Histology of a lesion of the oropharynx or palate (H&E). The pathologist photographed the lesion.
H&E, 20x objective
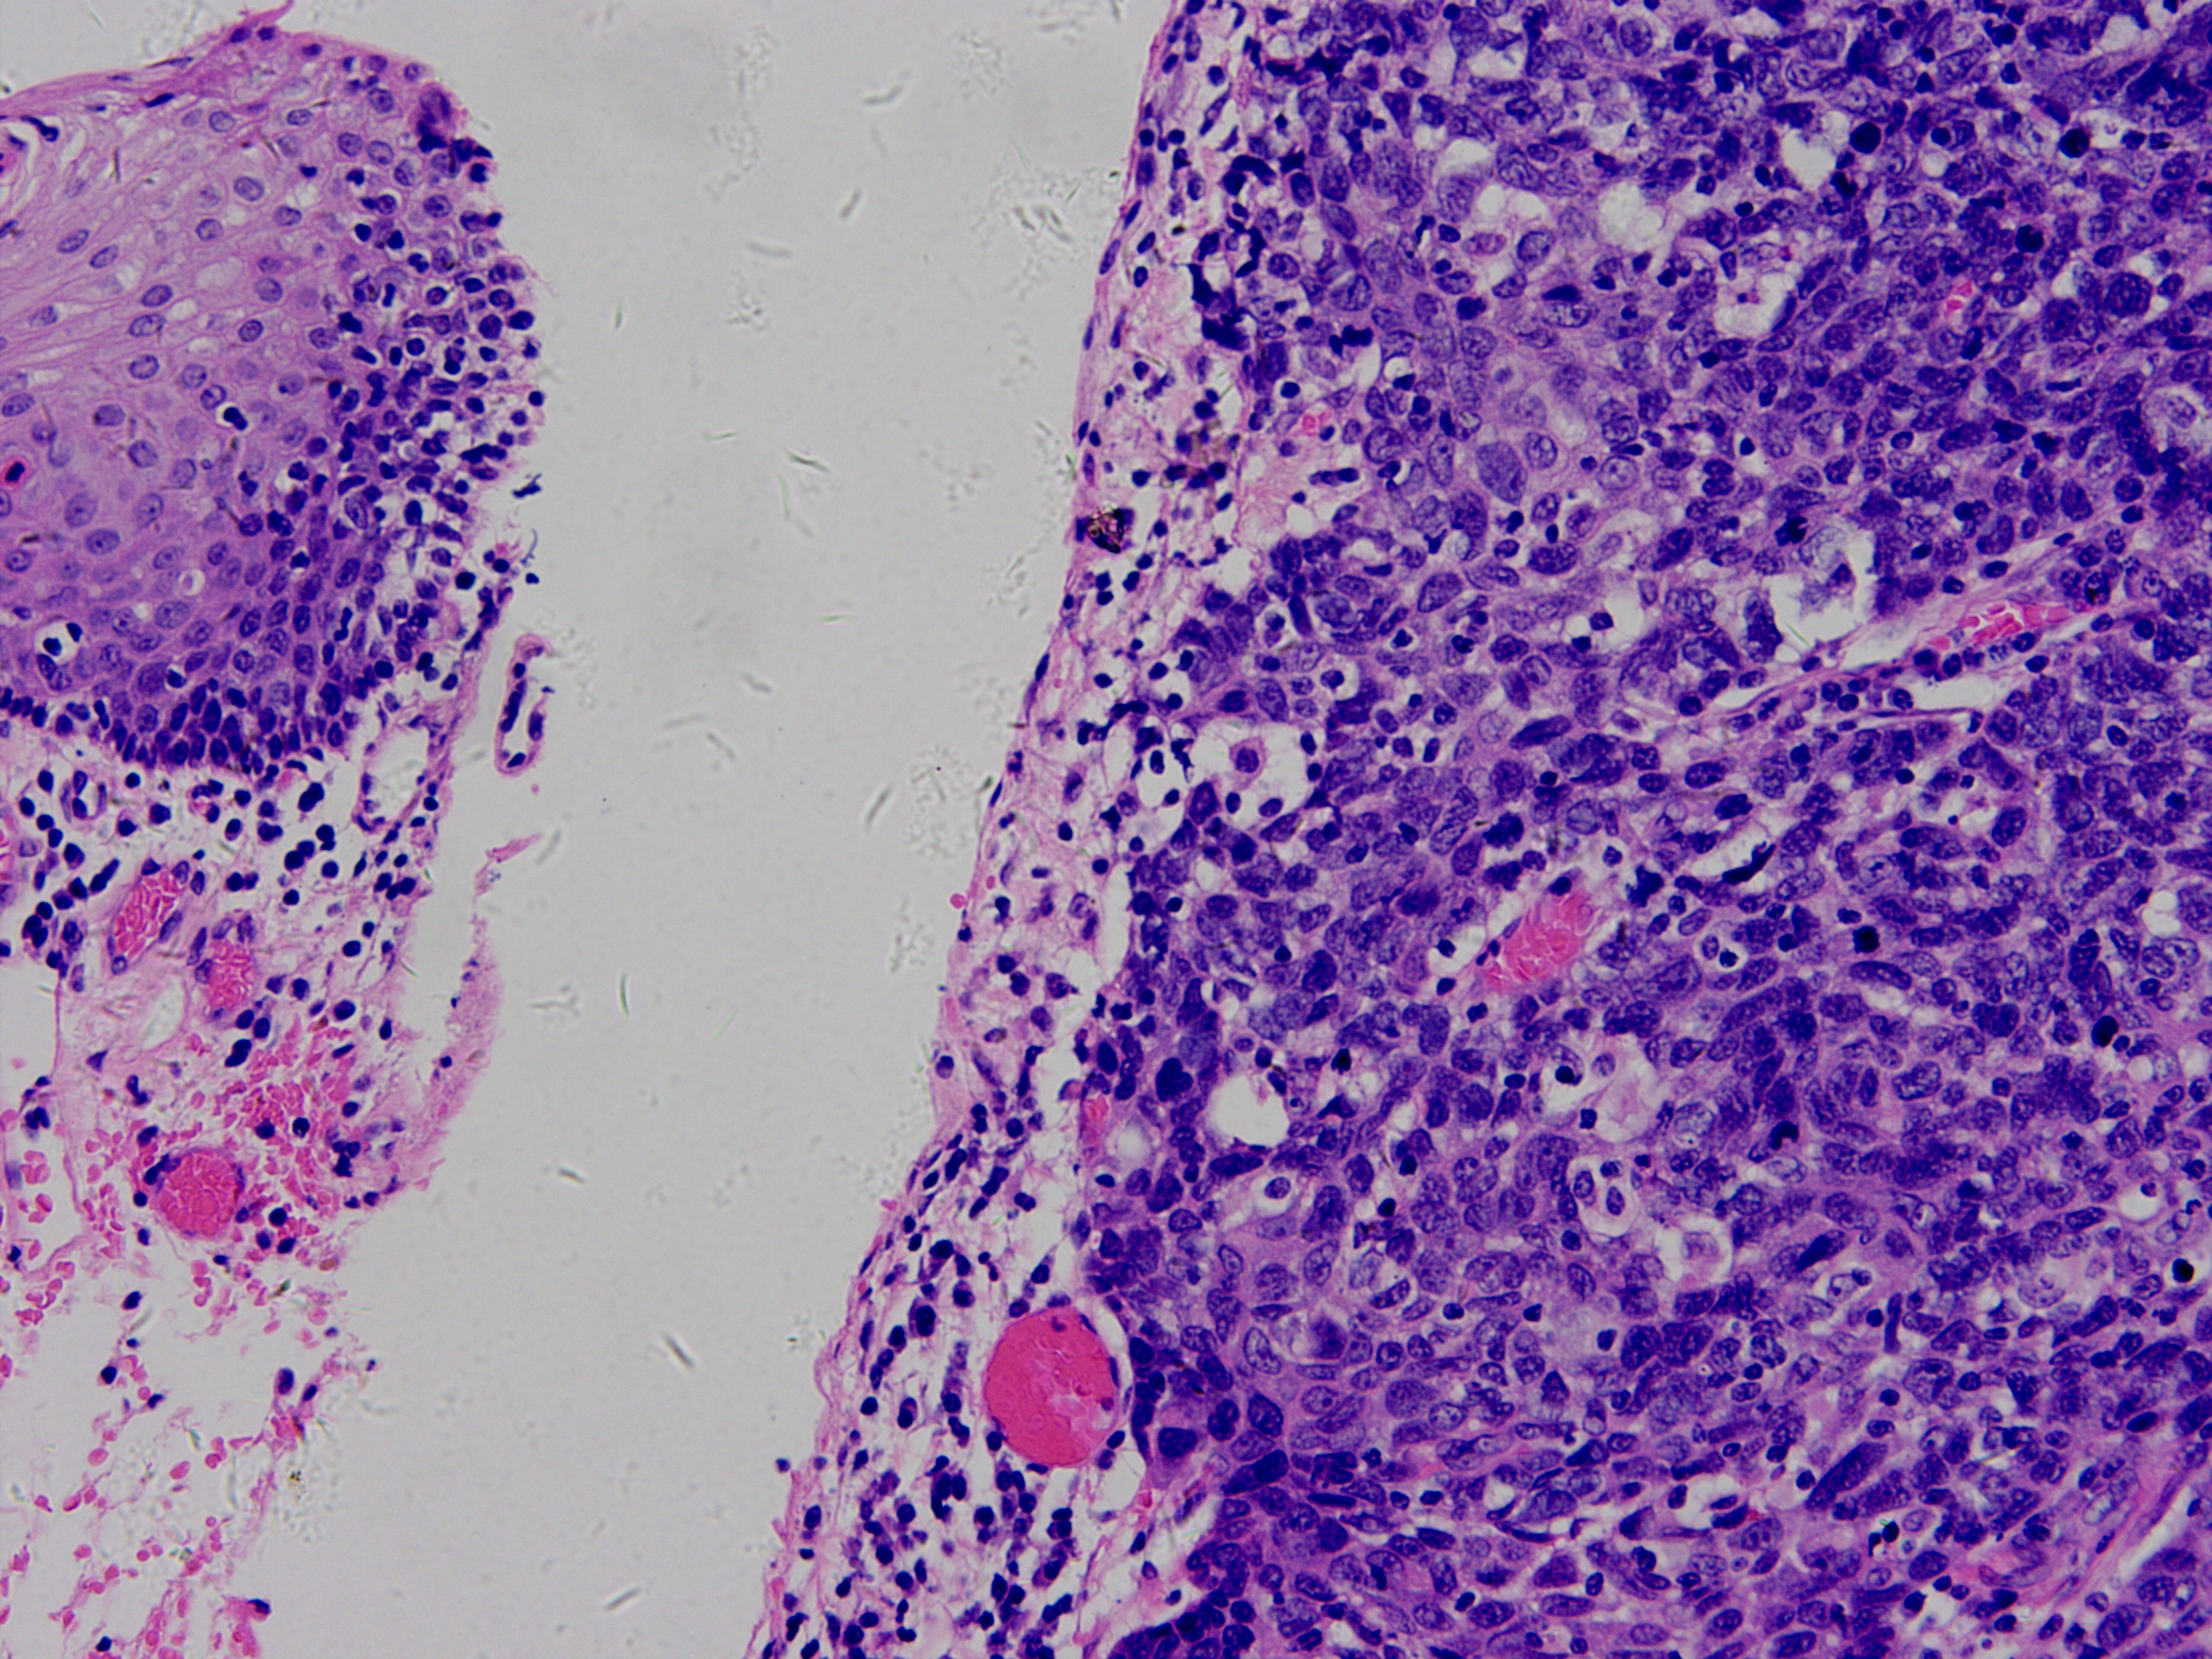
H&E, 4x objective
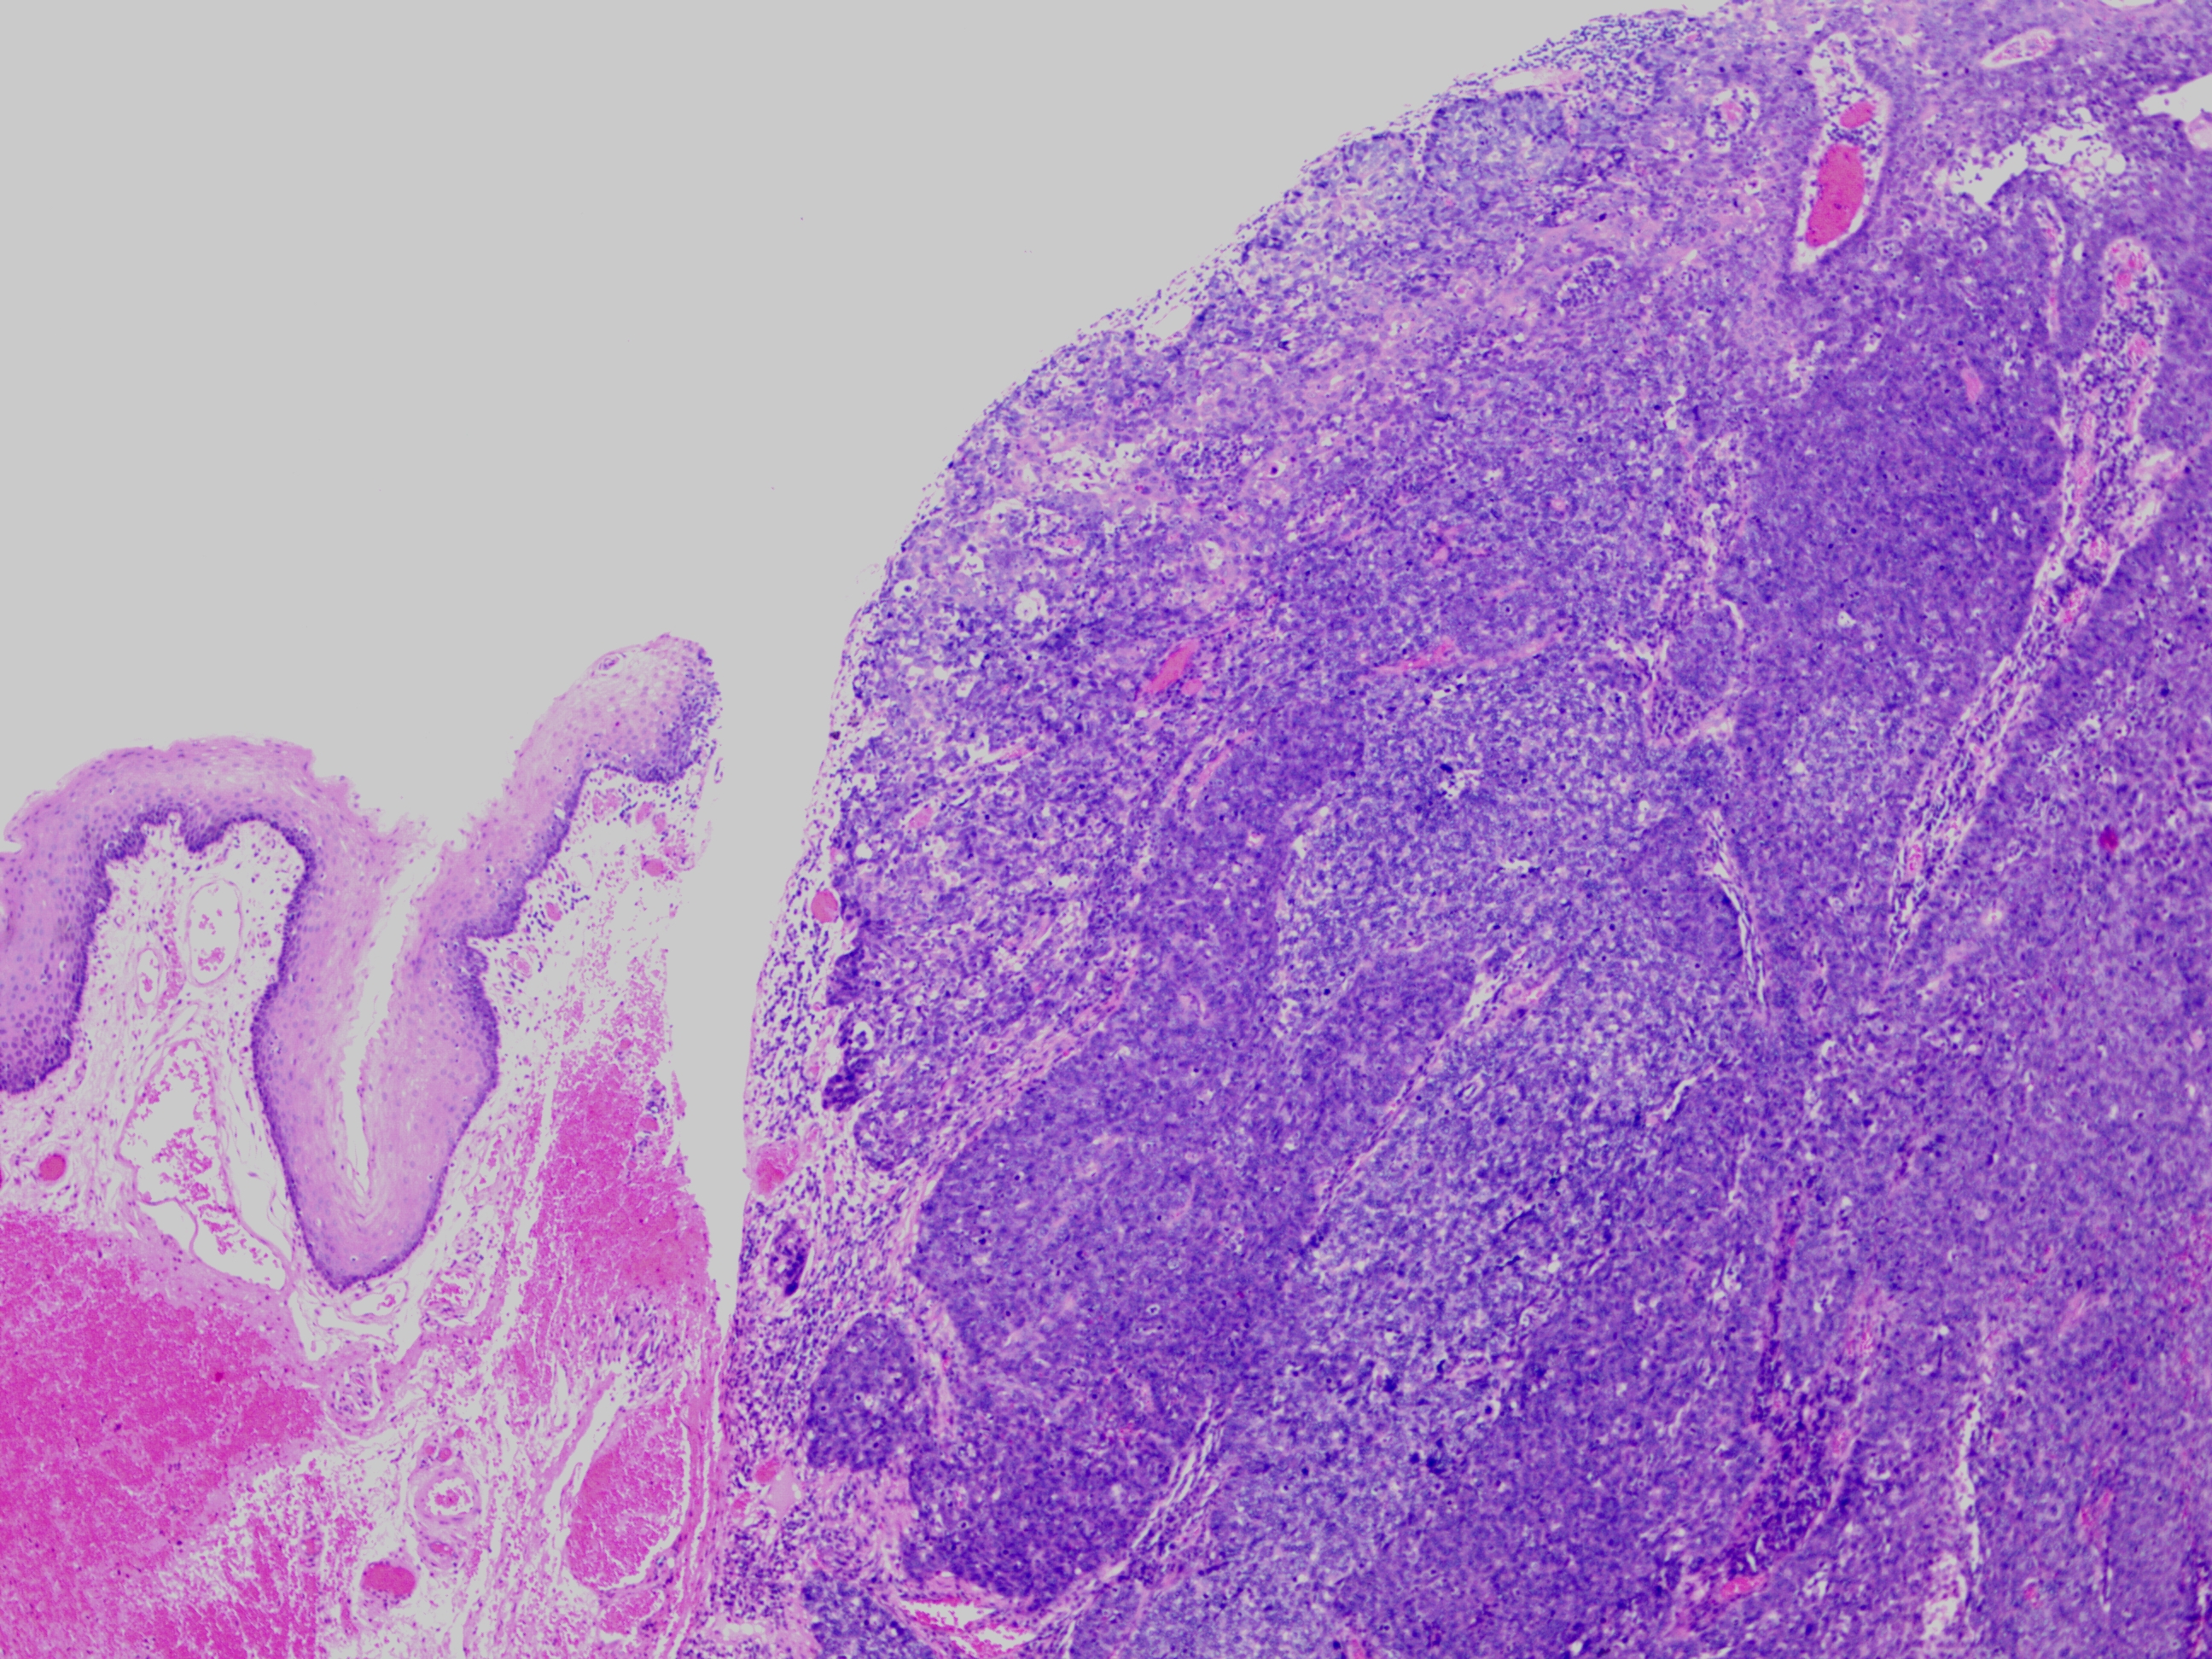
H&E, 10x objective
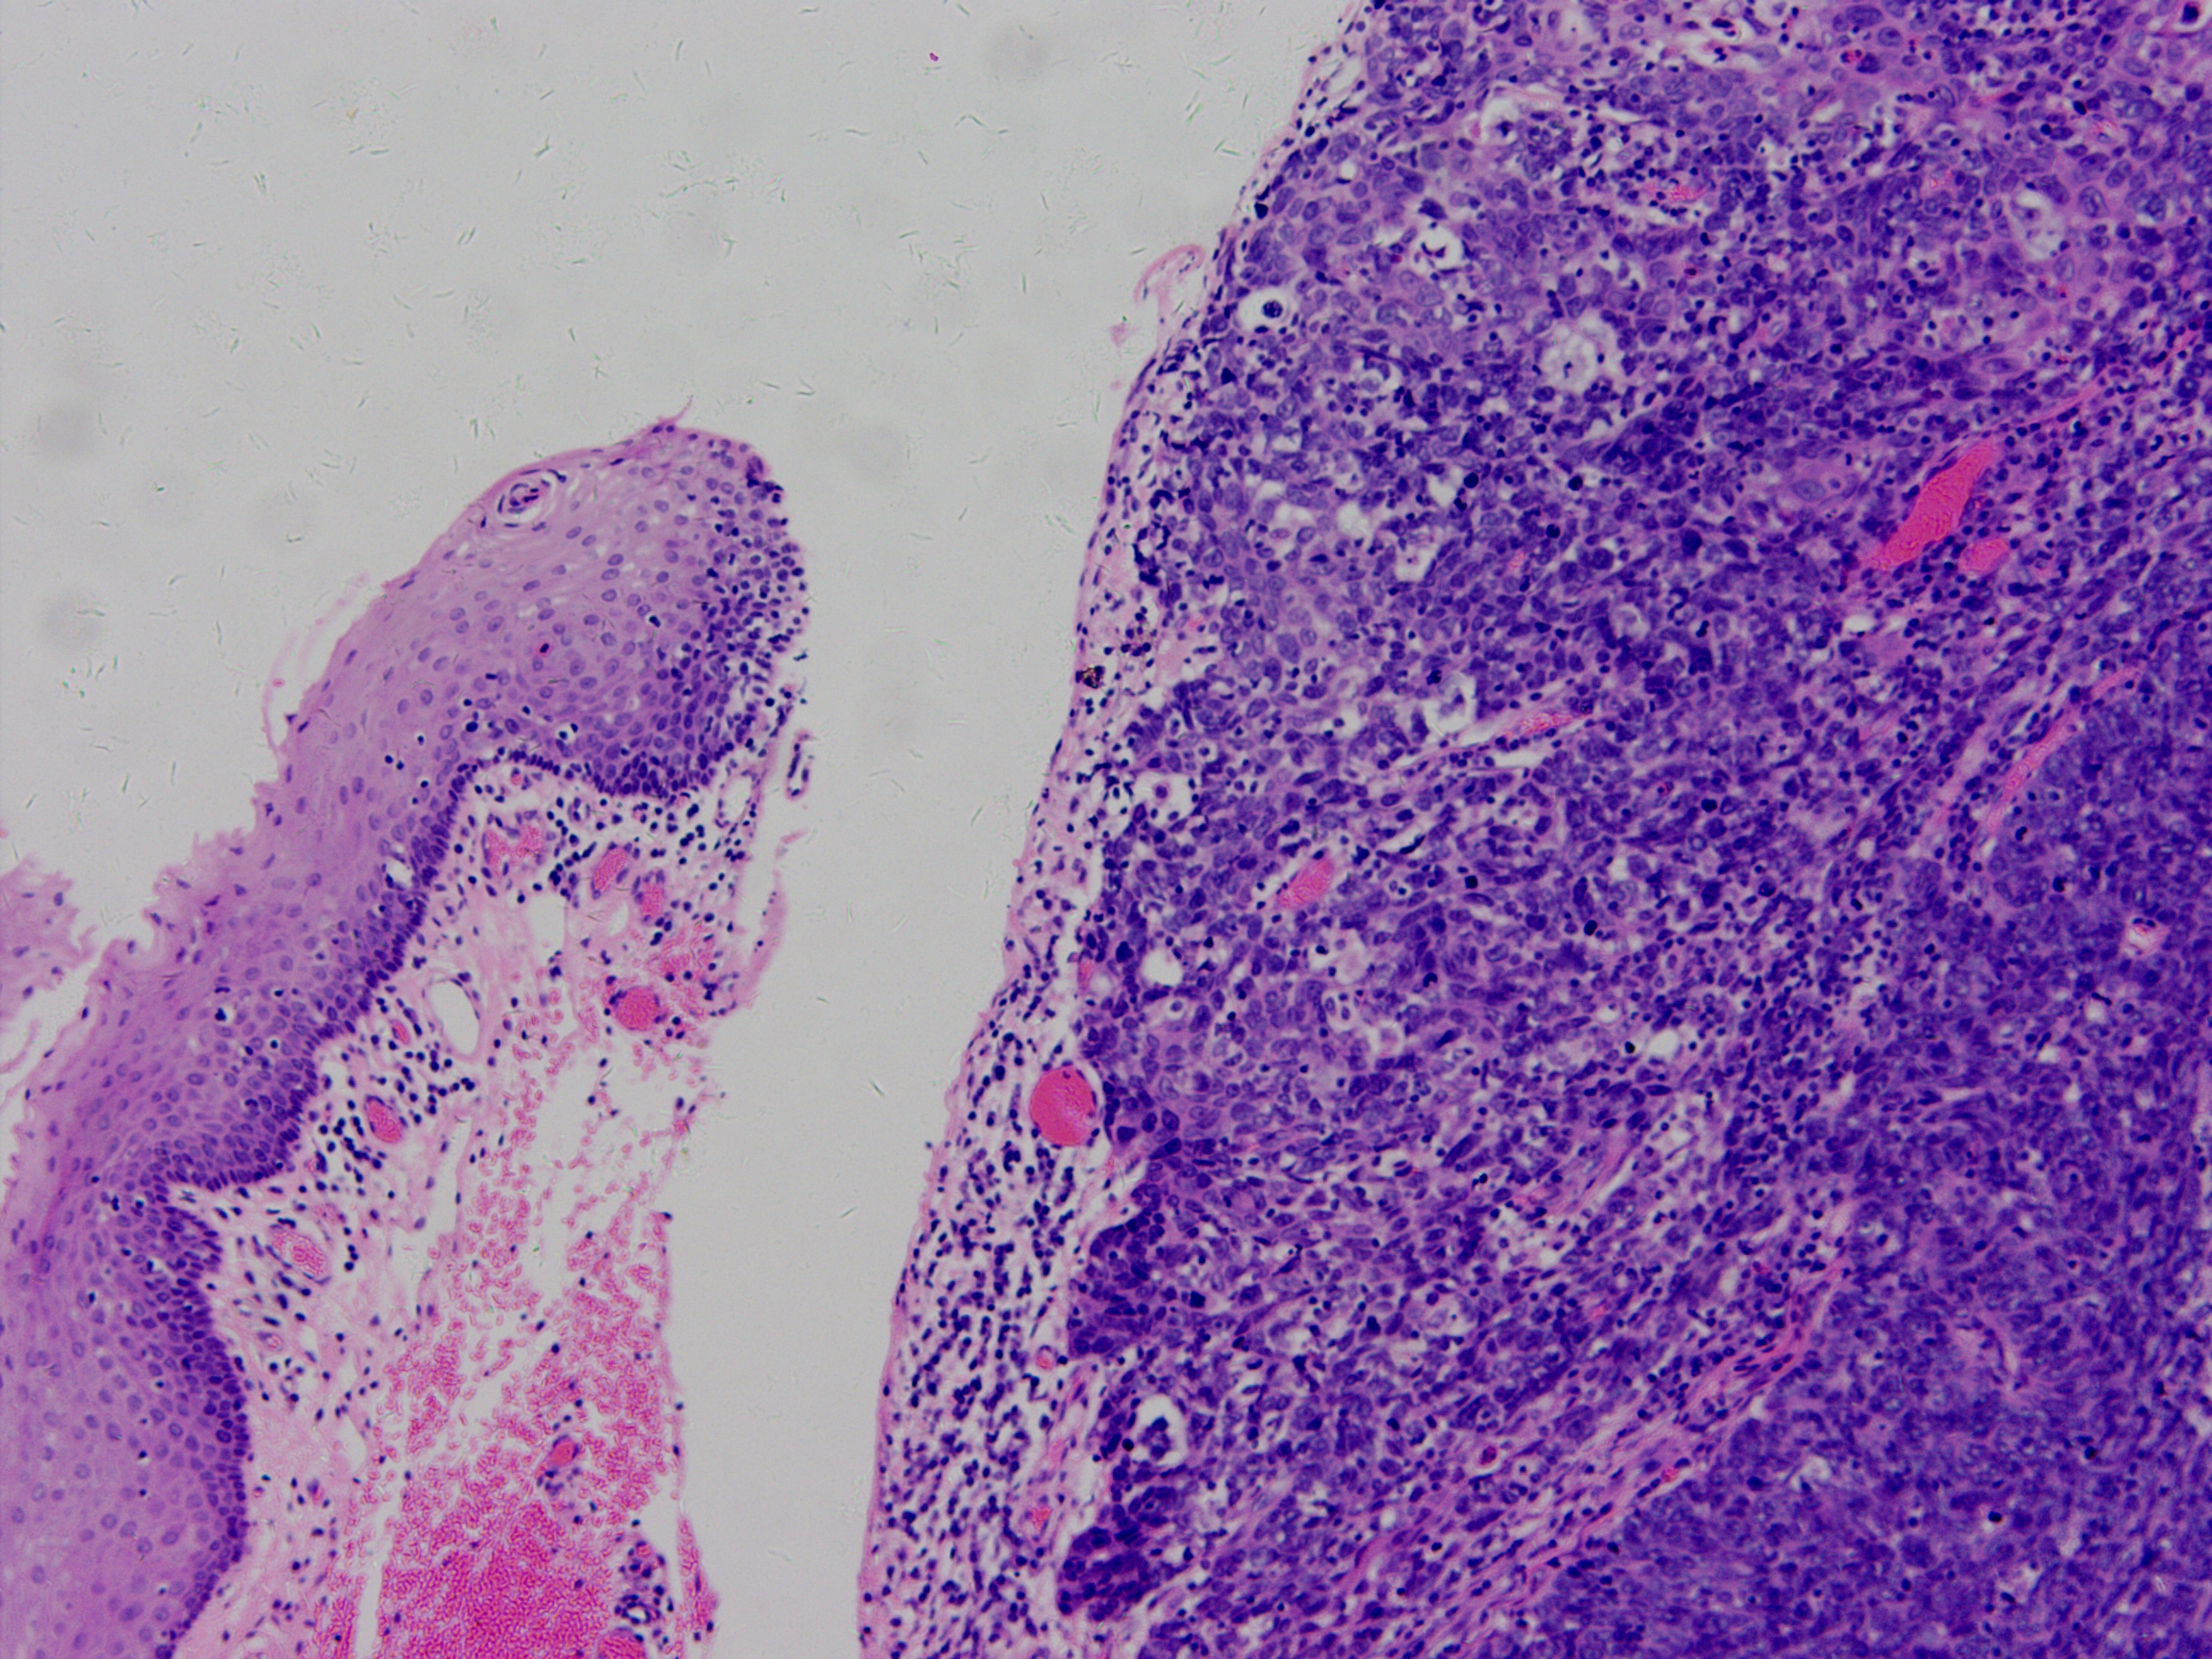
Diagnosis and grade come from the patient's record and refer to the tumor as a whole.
{
  "diagnosis": "squamous cell carcinoma",
  "differentiation": "poorly differentiated"
}